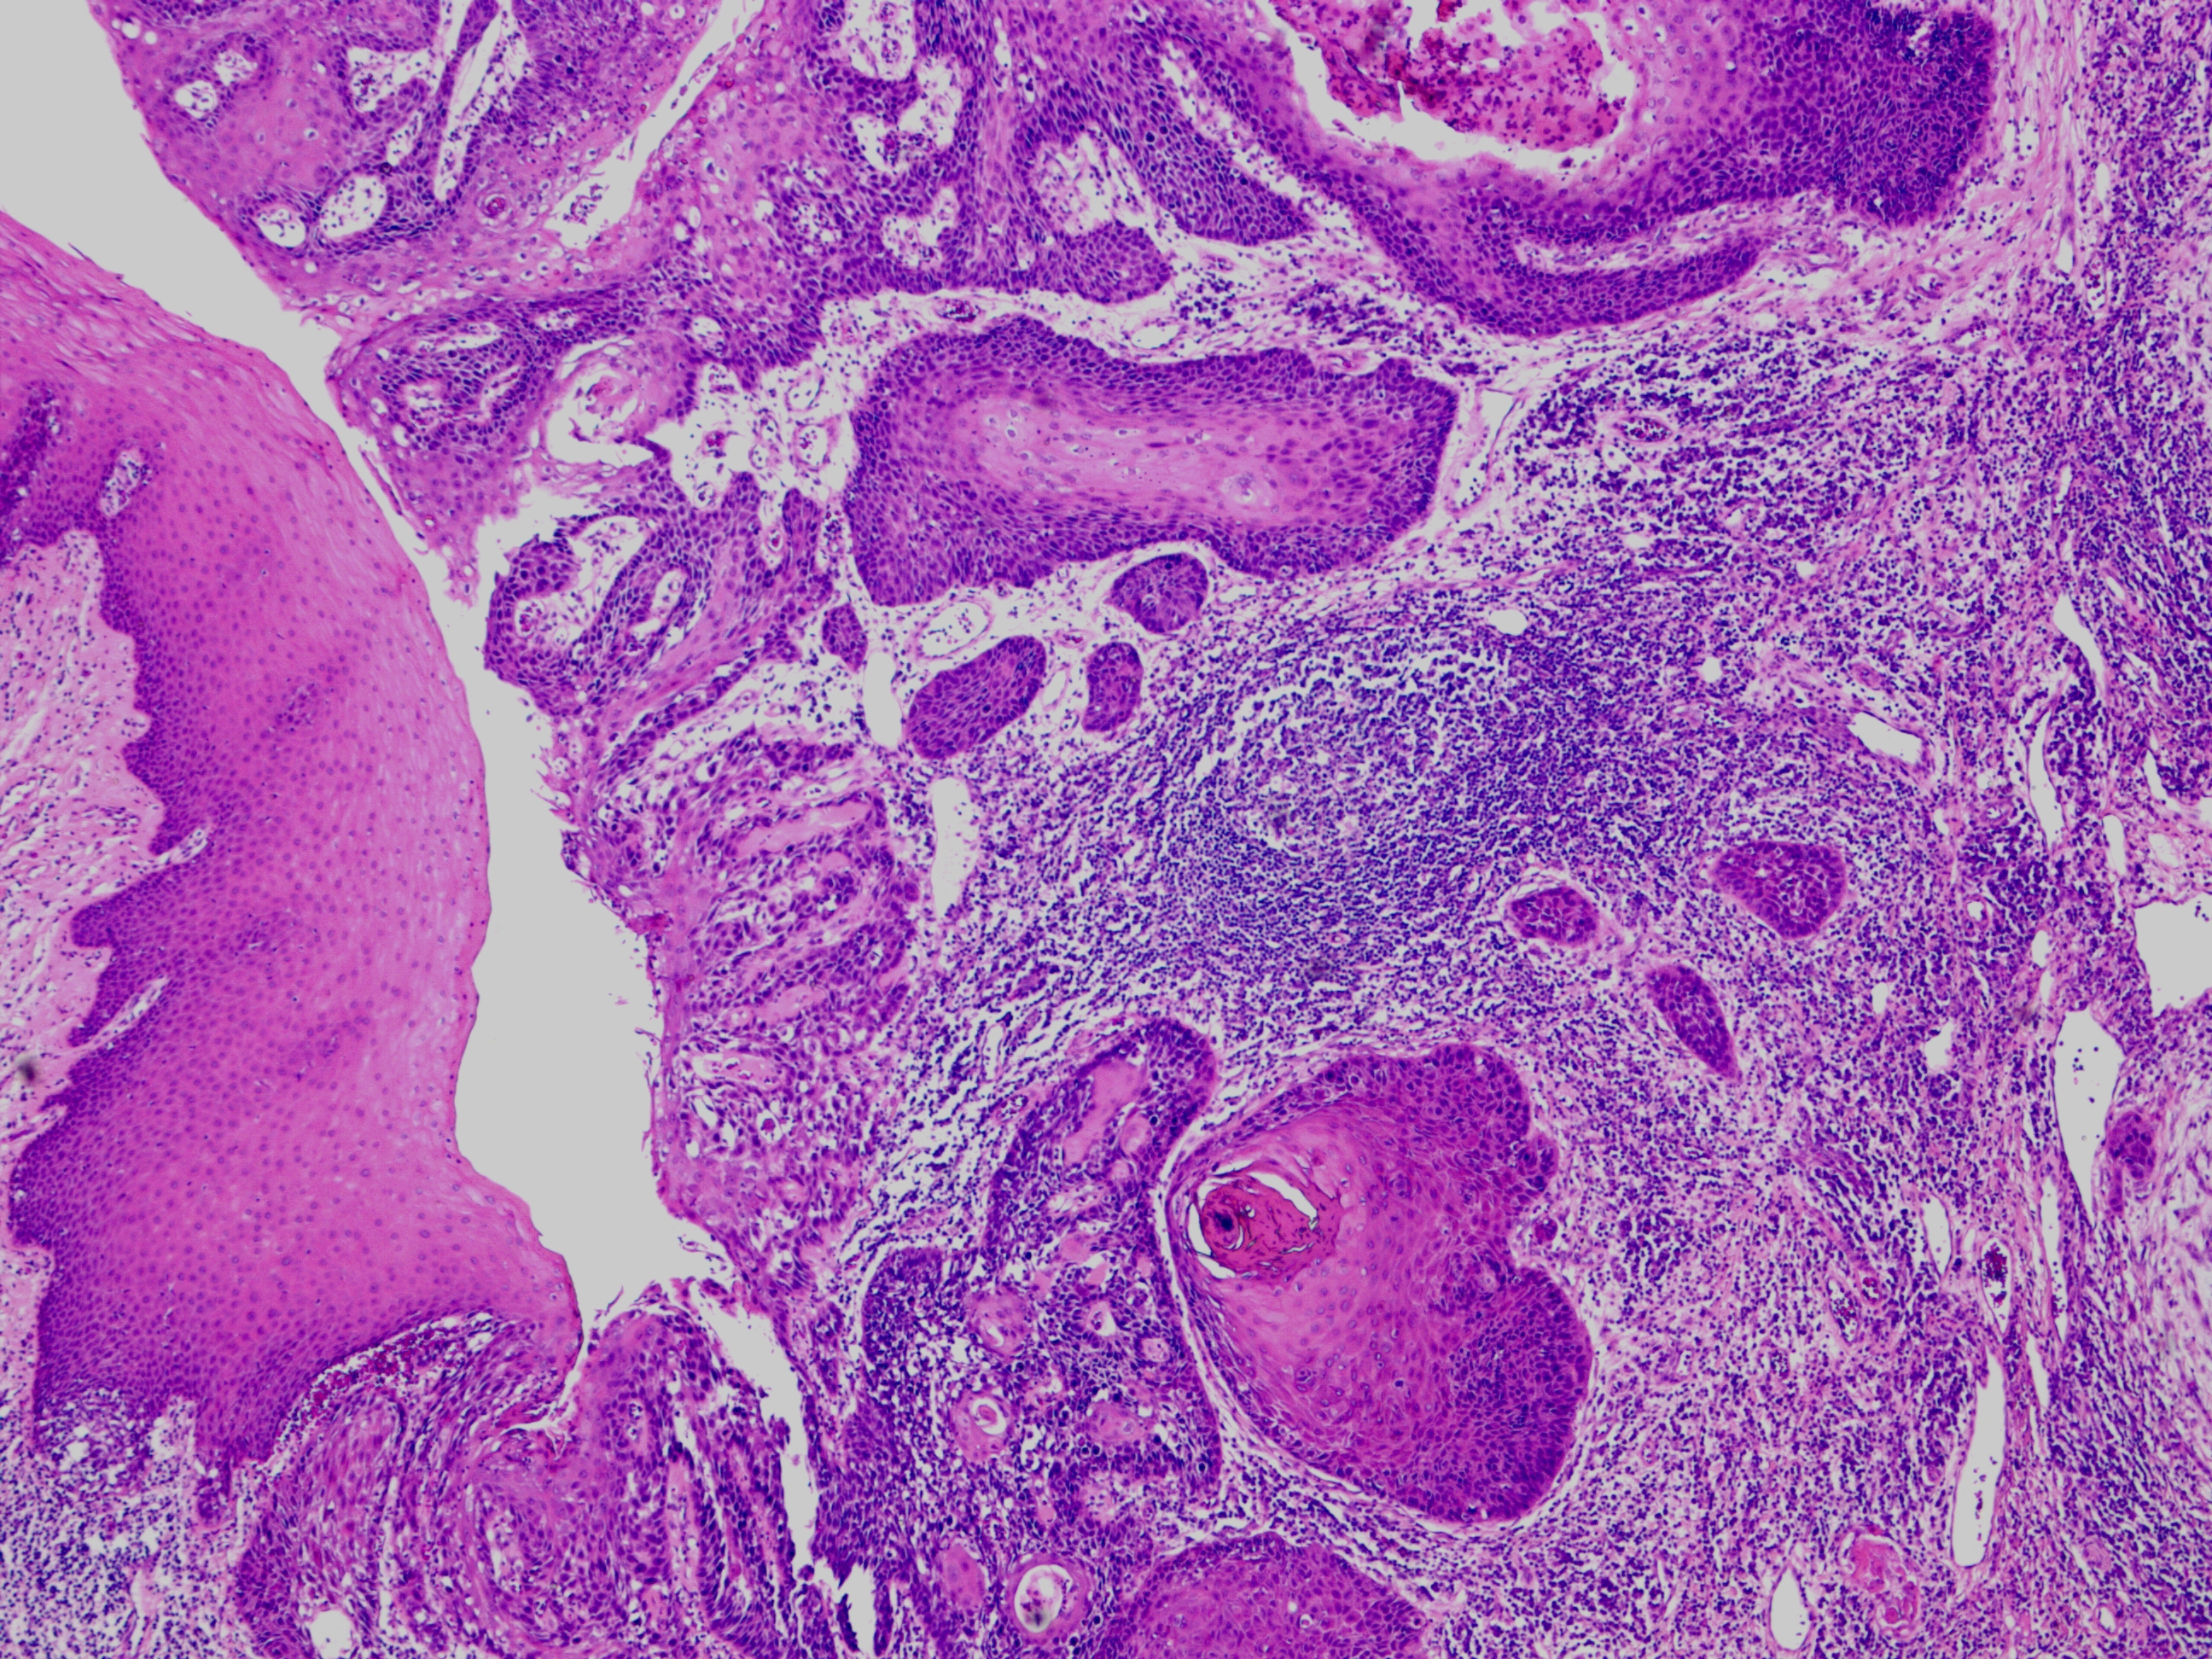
View 1: 4x objective.
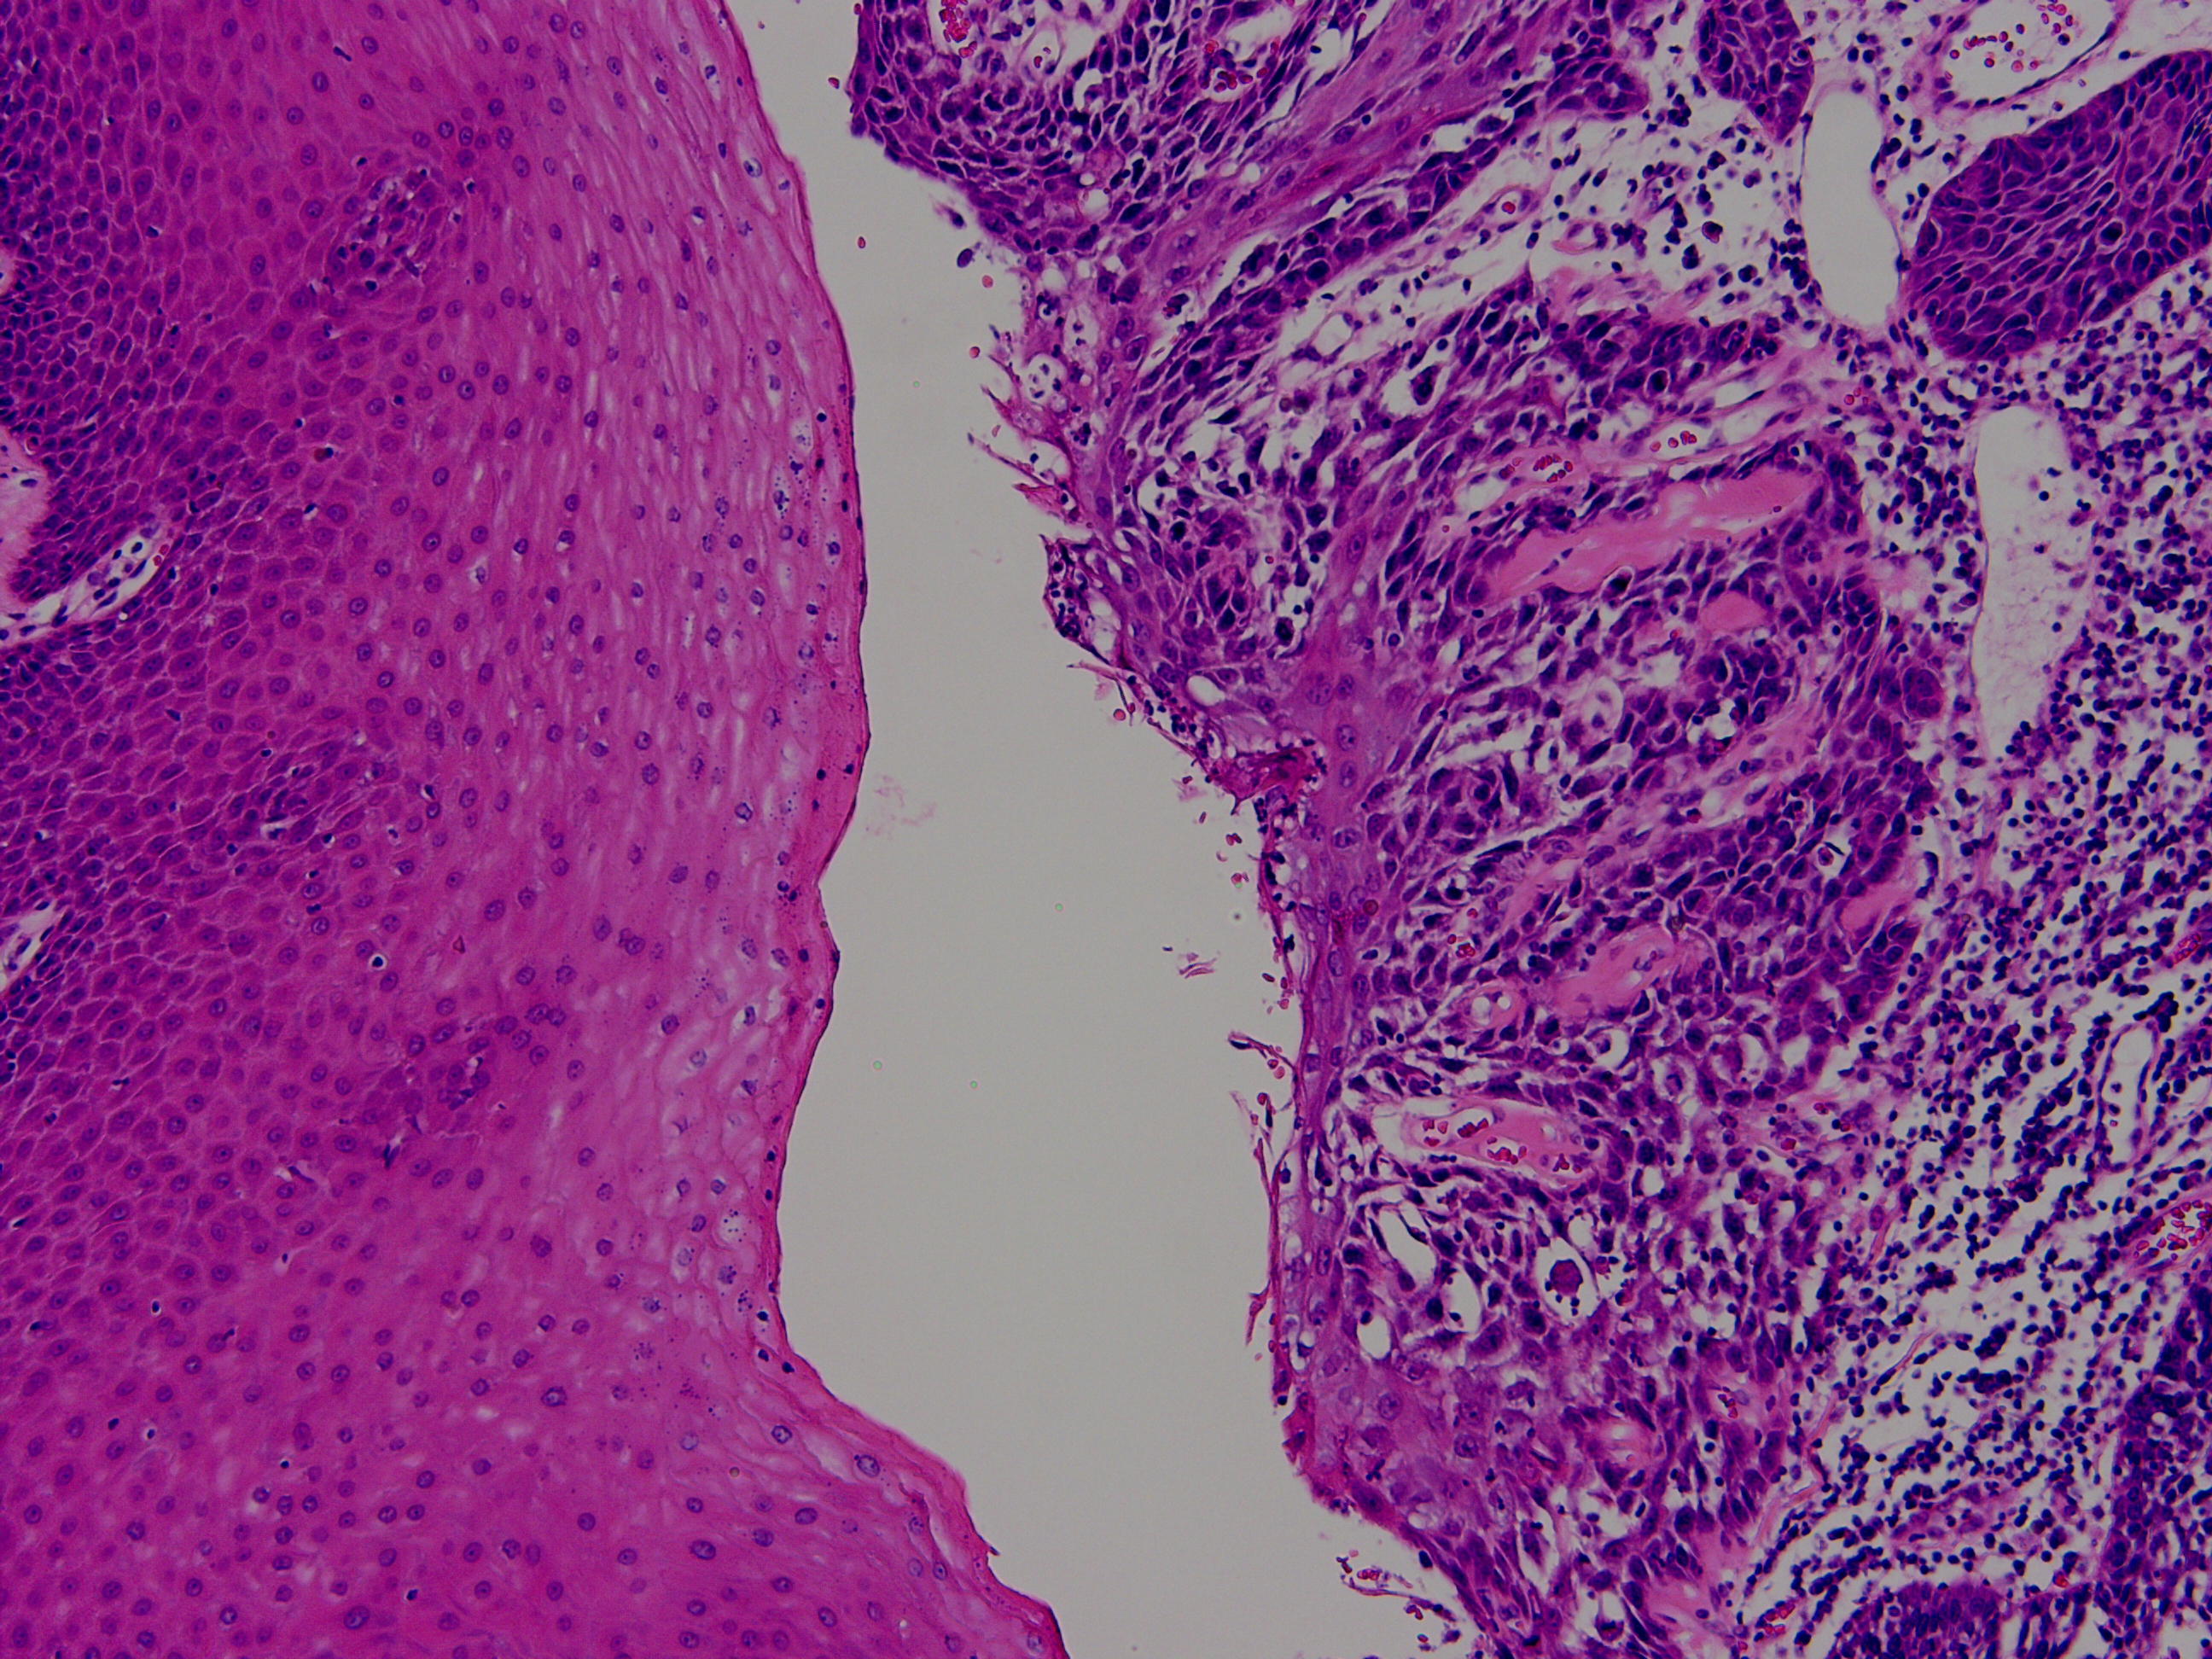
View 2: 10x objective.
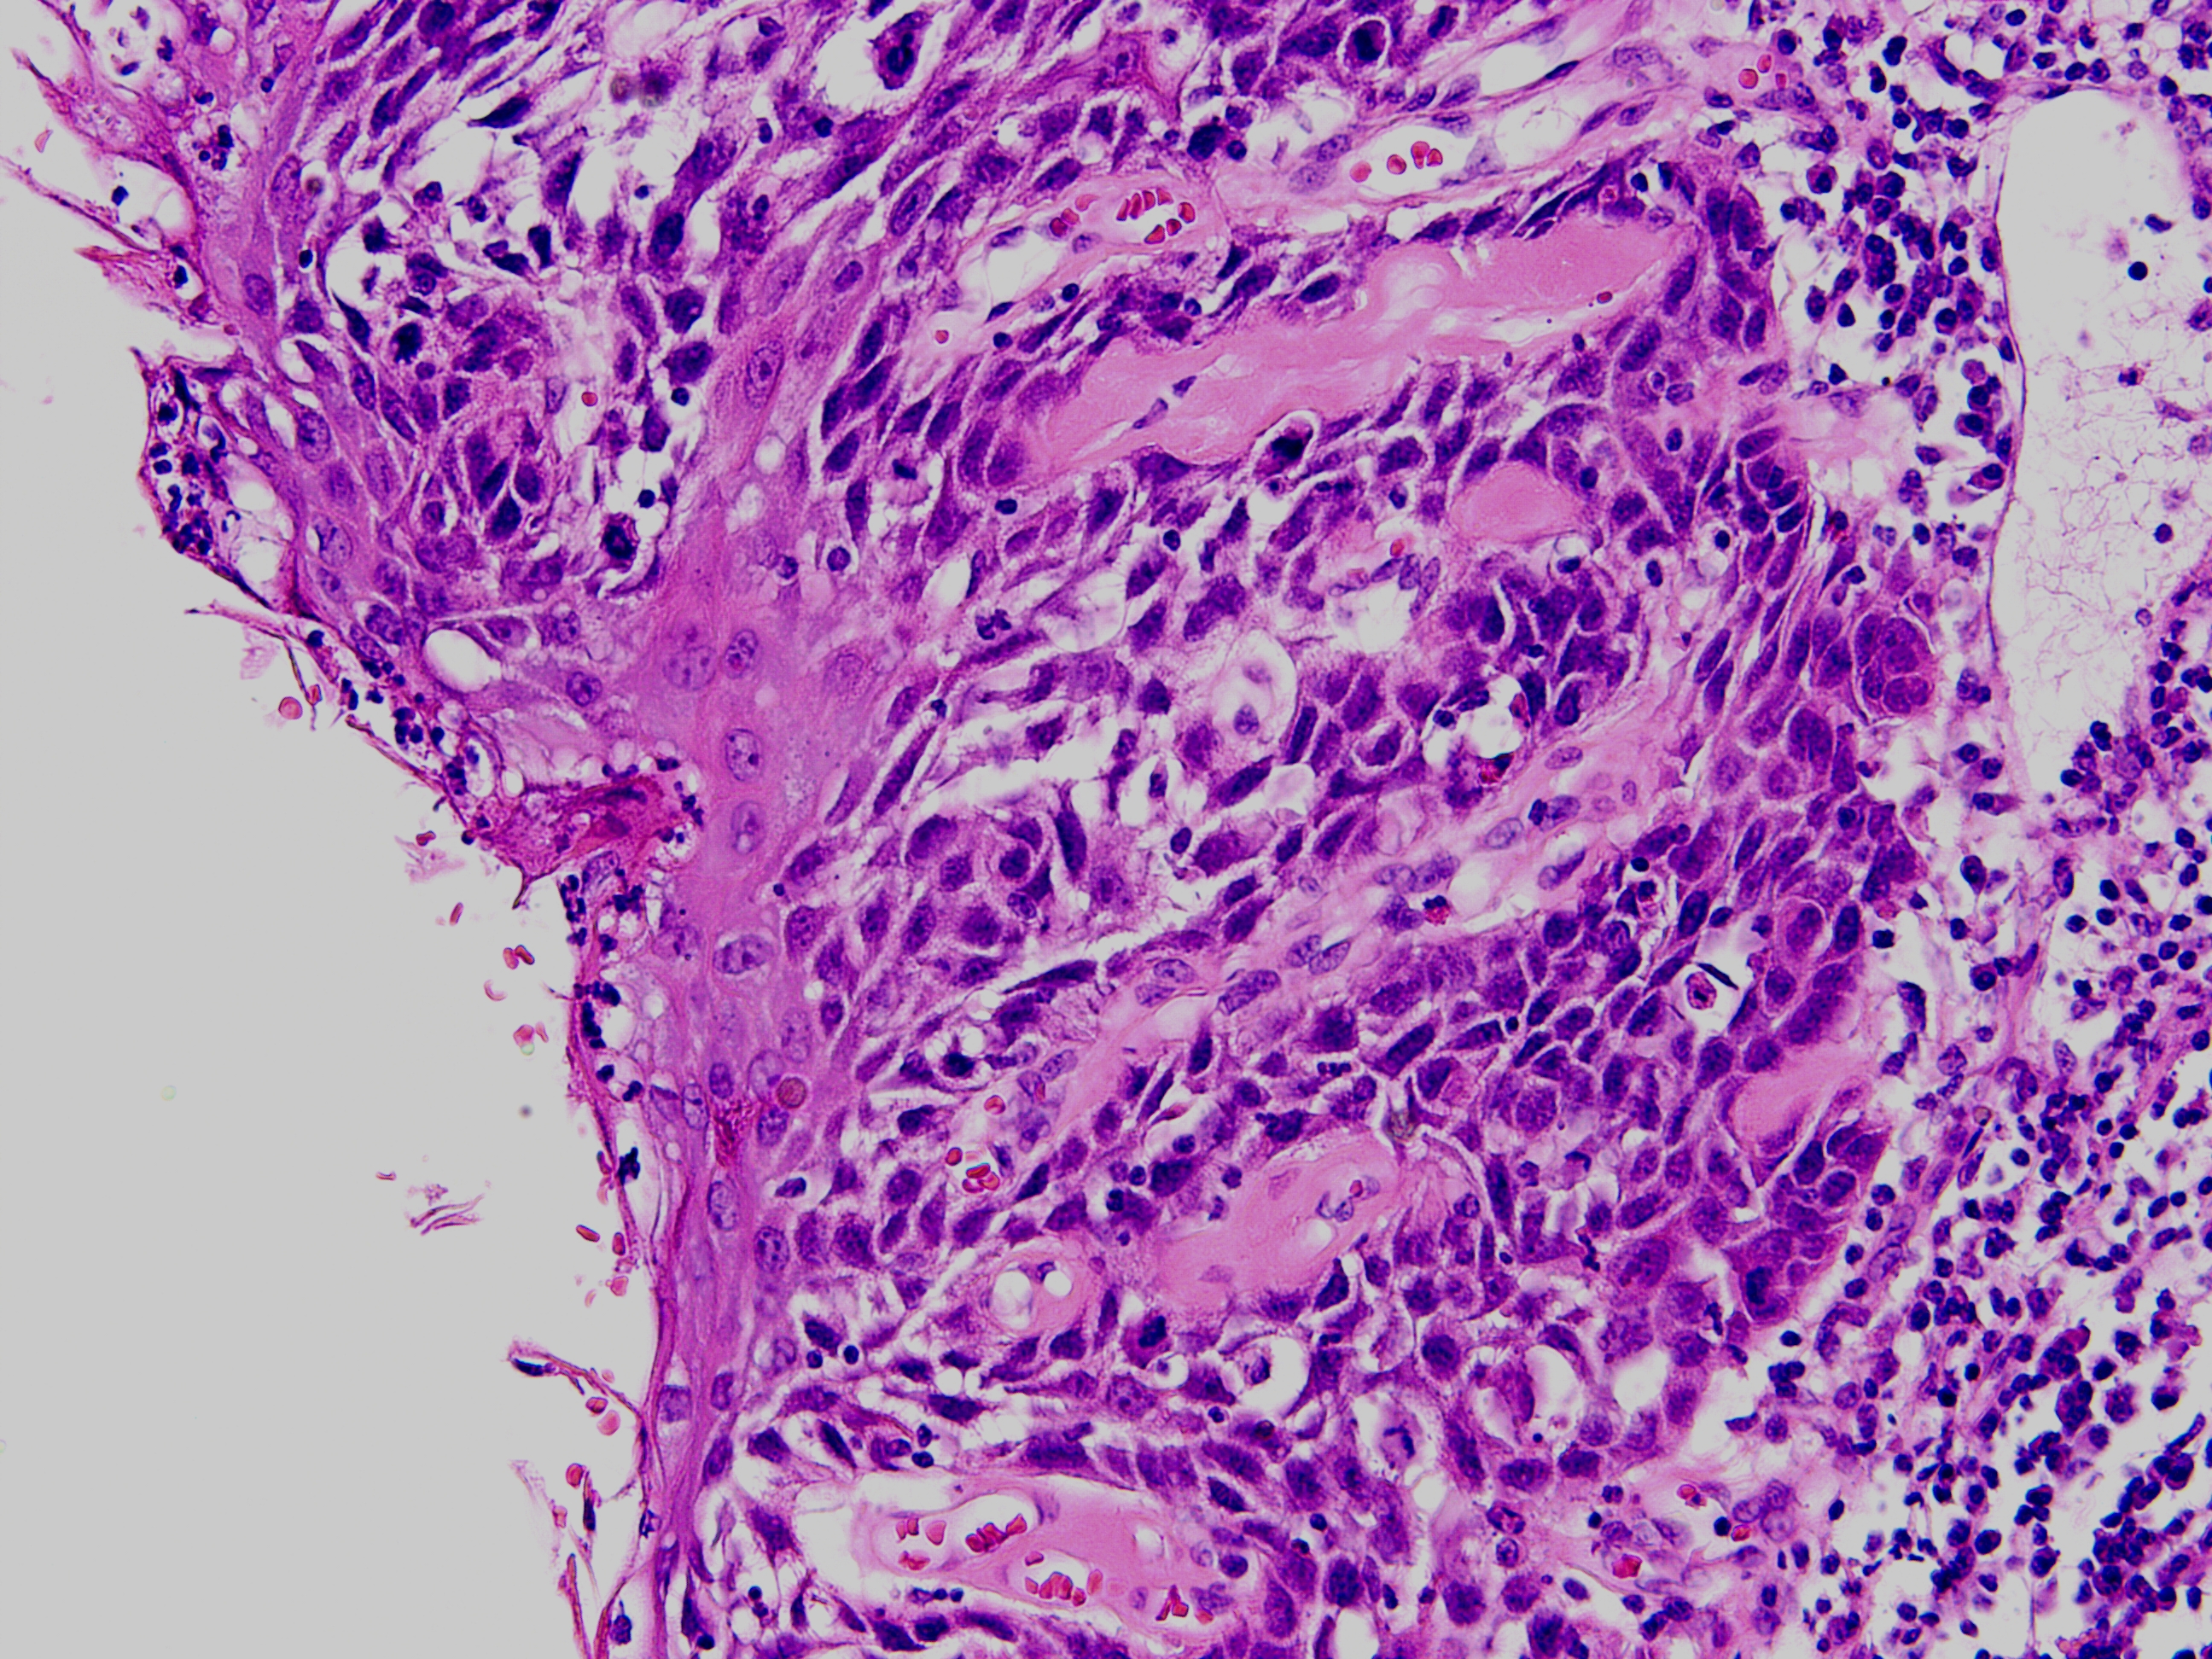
View 3: 20x objective.
Paraffin section from the tongue, H&E: three views of one area from the tumor.
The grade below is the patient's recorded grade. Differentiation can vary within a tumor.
The tumor was diagnosed as squamous cell carcinoma (SCC), moderately differentiated.